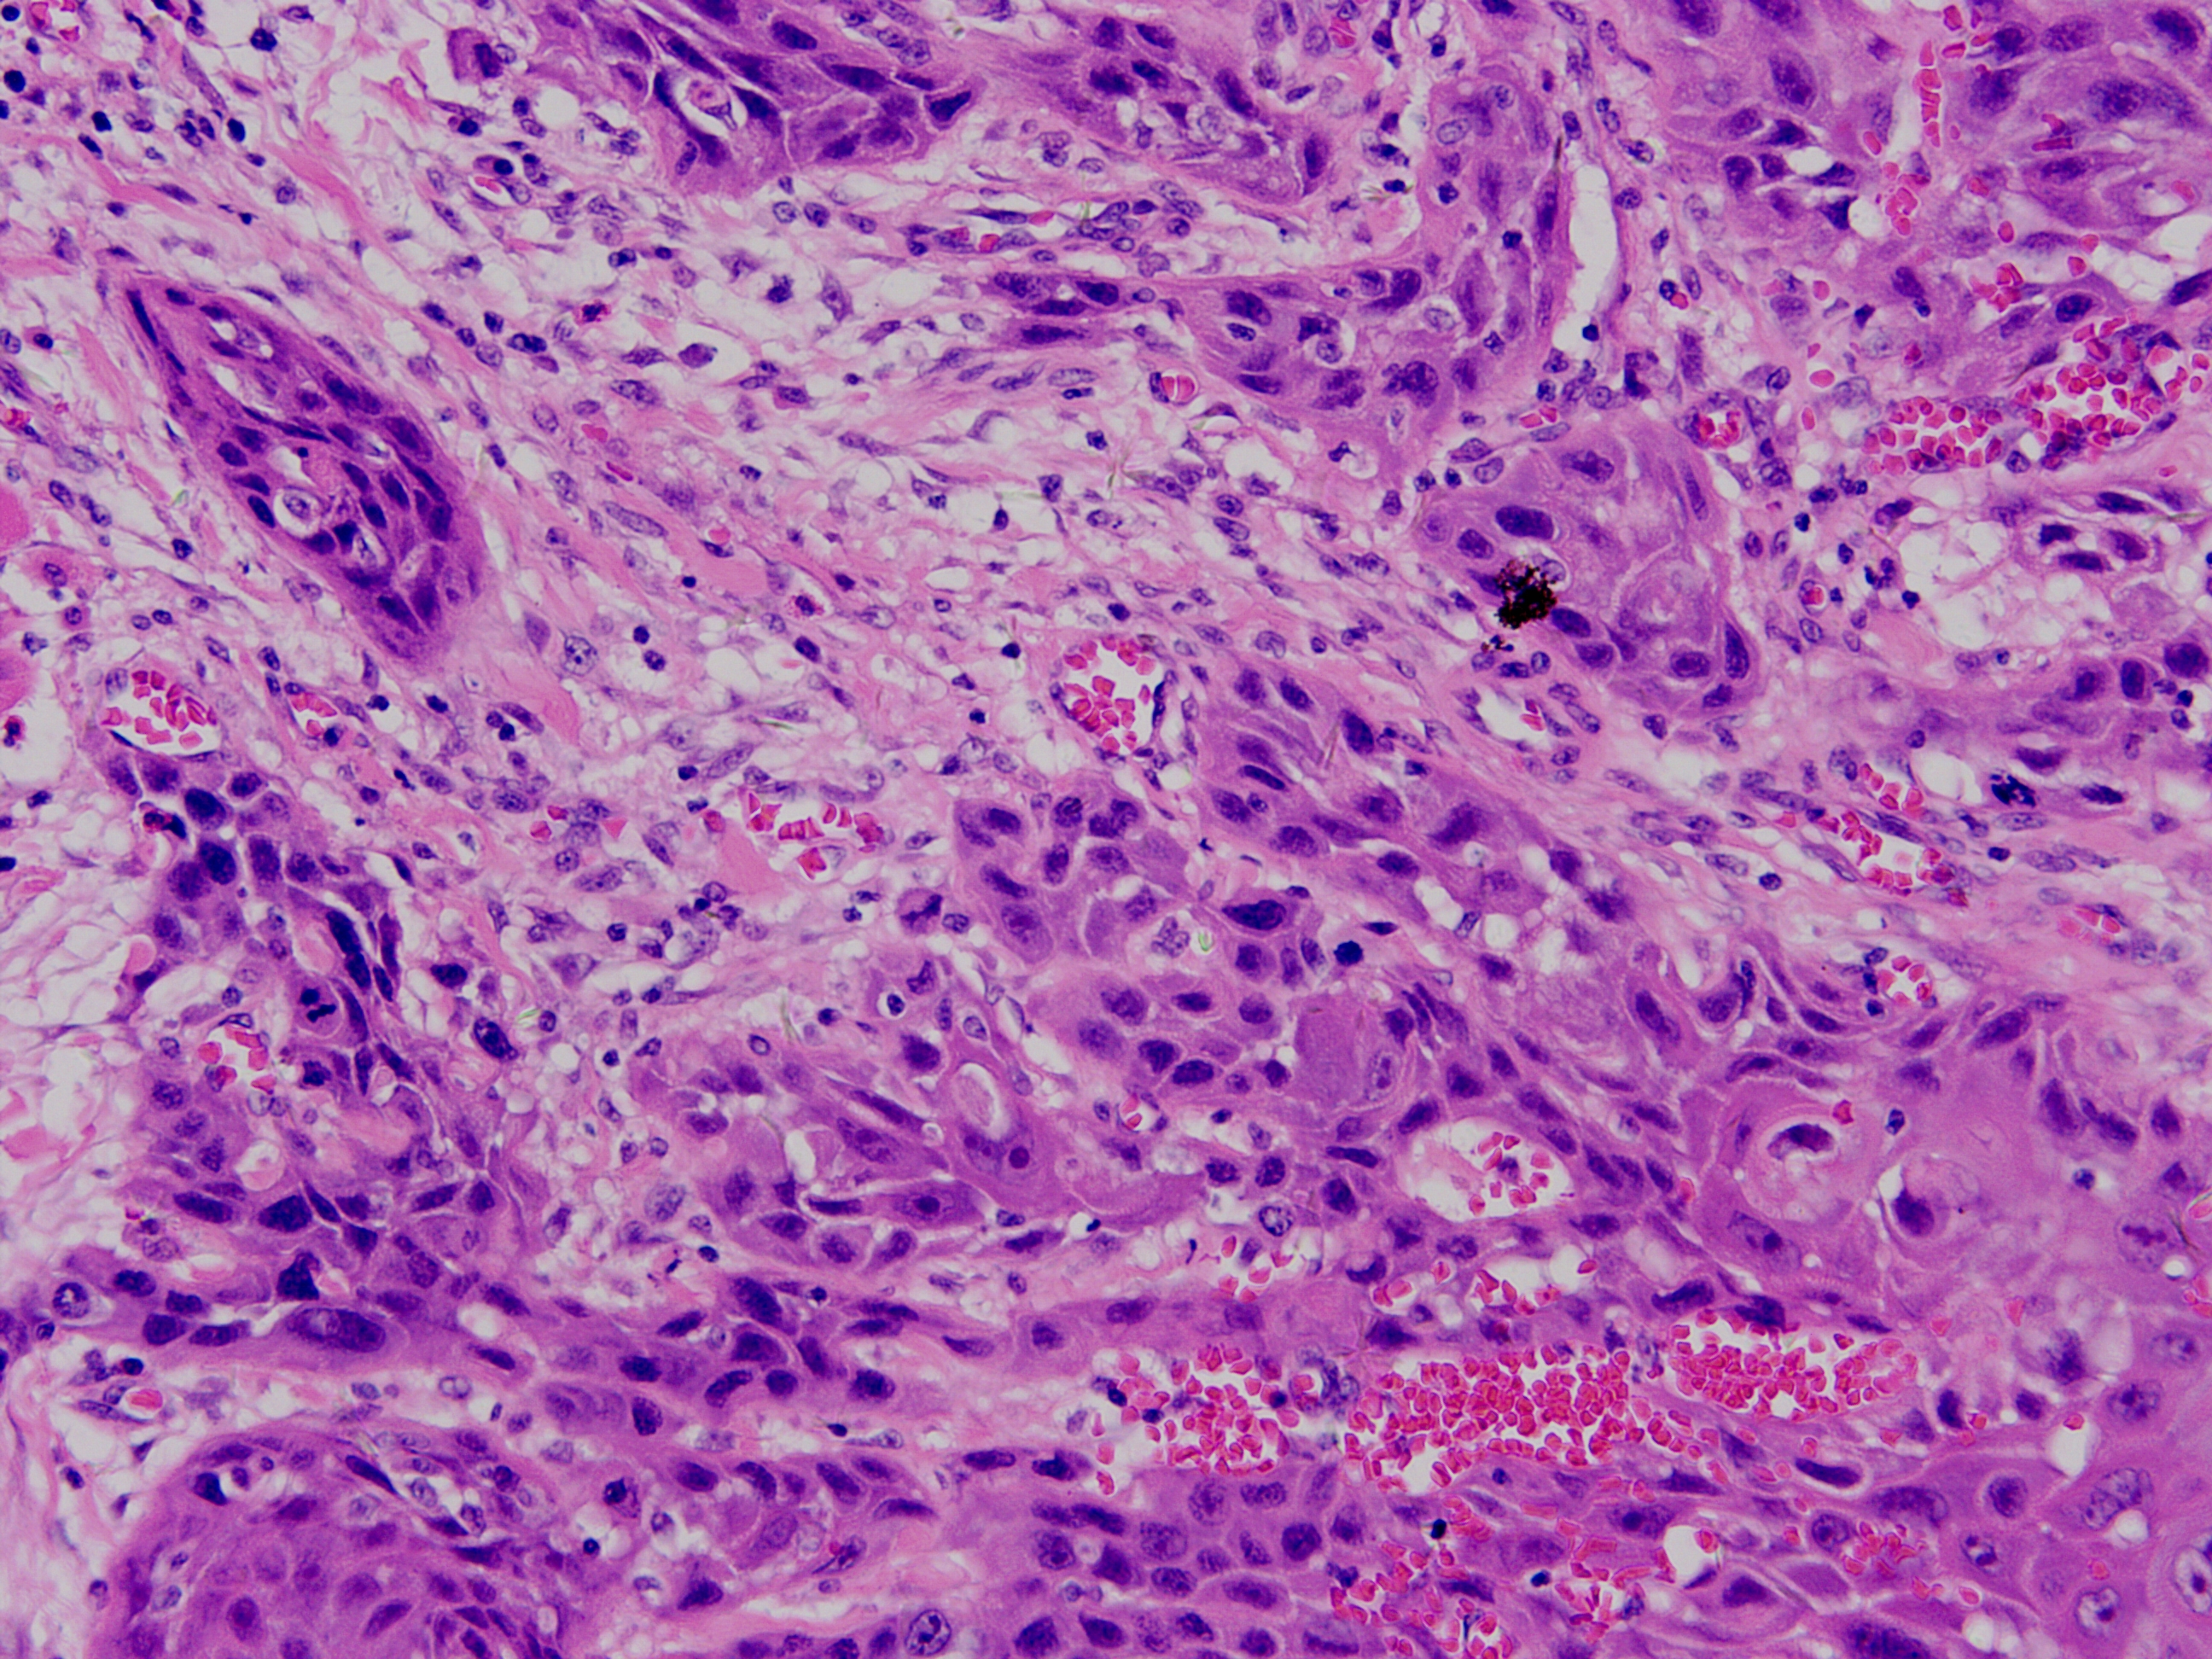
(H&E, 20x objective)
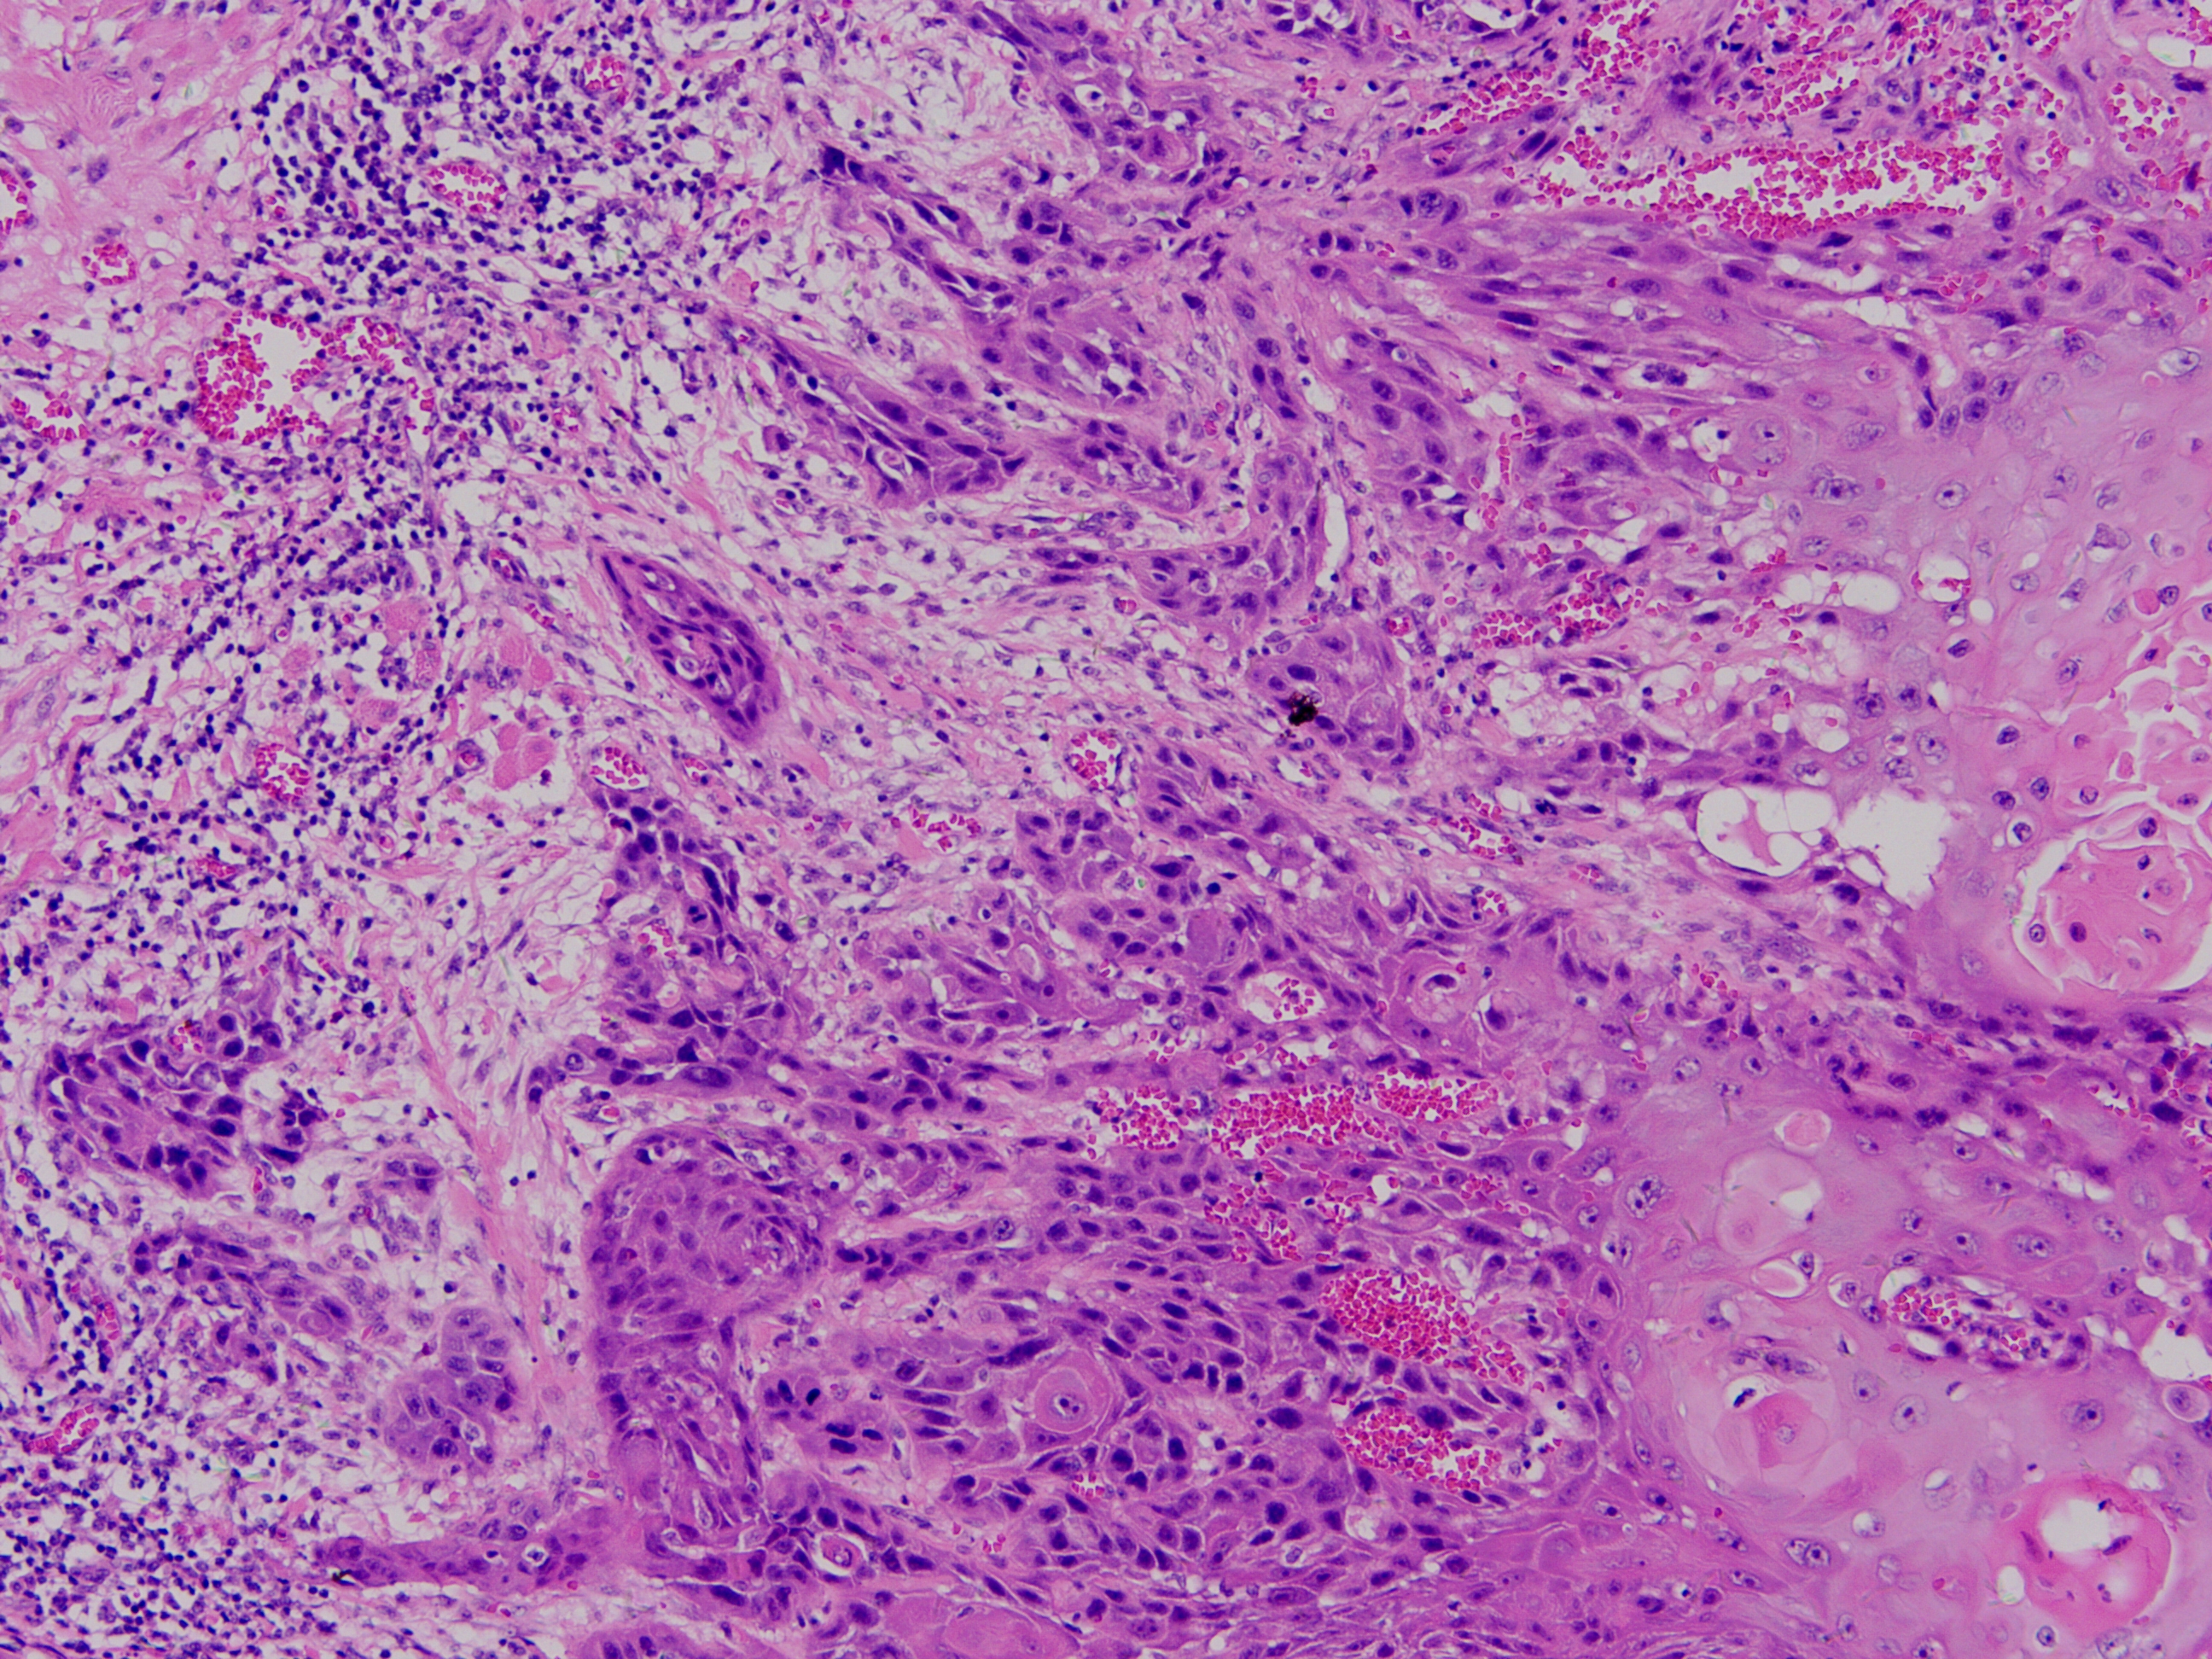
(H&E, 10x objective)
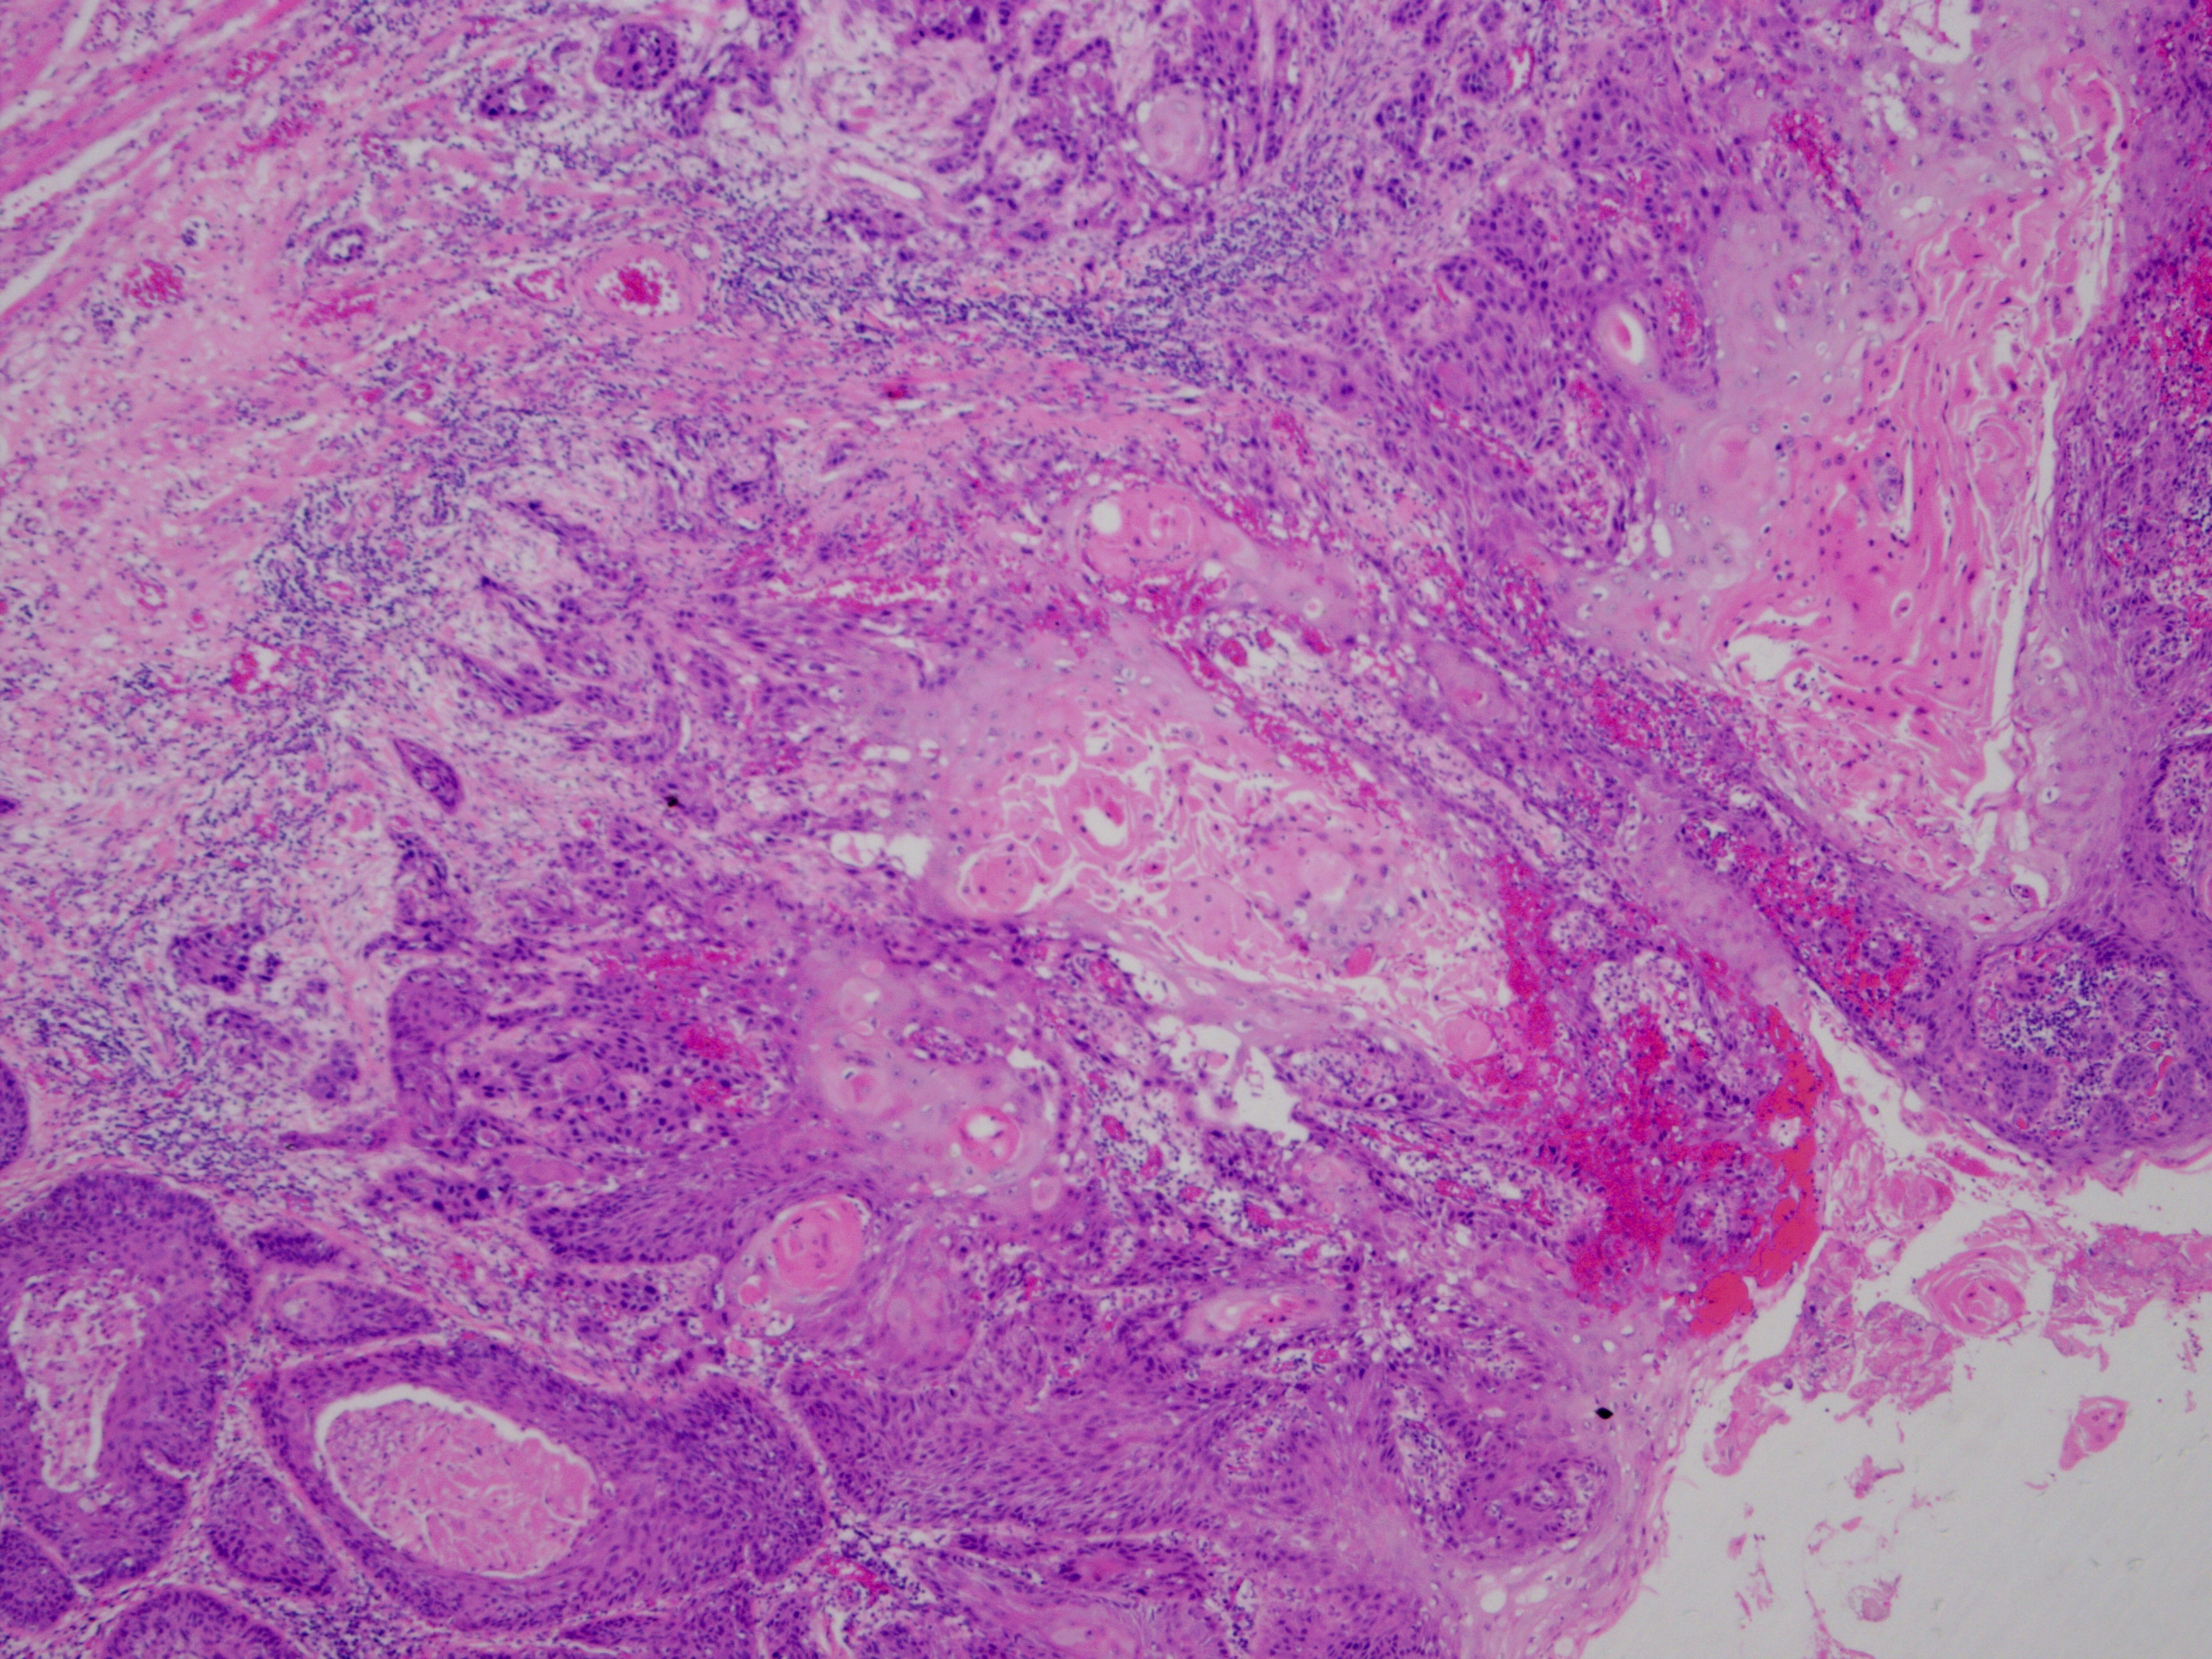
(H&E, 4x objective)
H&E section from the buccal mucosa showing the central part of the tumor.
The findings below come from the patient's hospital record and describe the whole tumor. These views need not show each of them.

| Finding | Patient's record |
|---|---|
| Diagnosis | squamous cell carcinoma |
| Differentiation | well differentiated |
| Intravascular tumor emboli | not recorded |
| Perineural invasion (PNI) | not recorded |
| Regional lymph node metastasis | present |
| Surgical margin | clear of tumor |